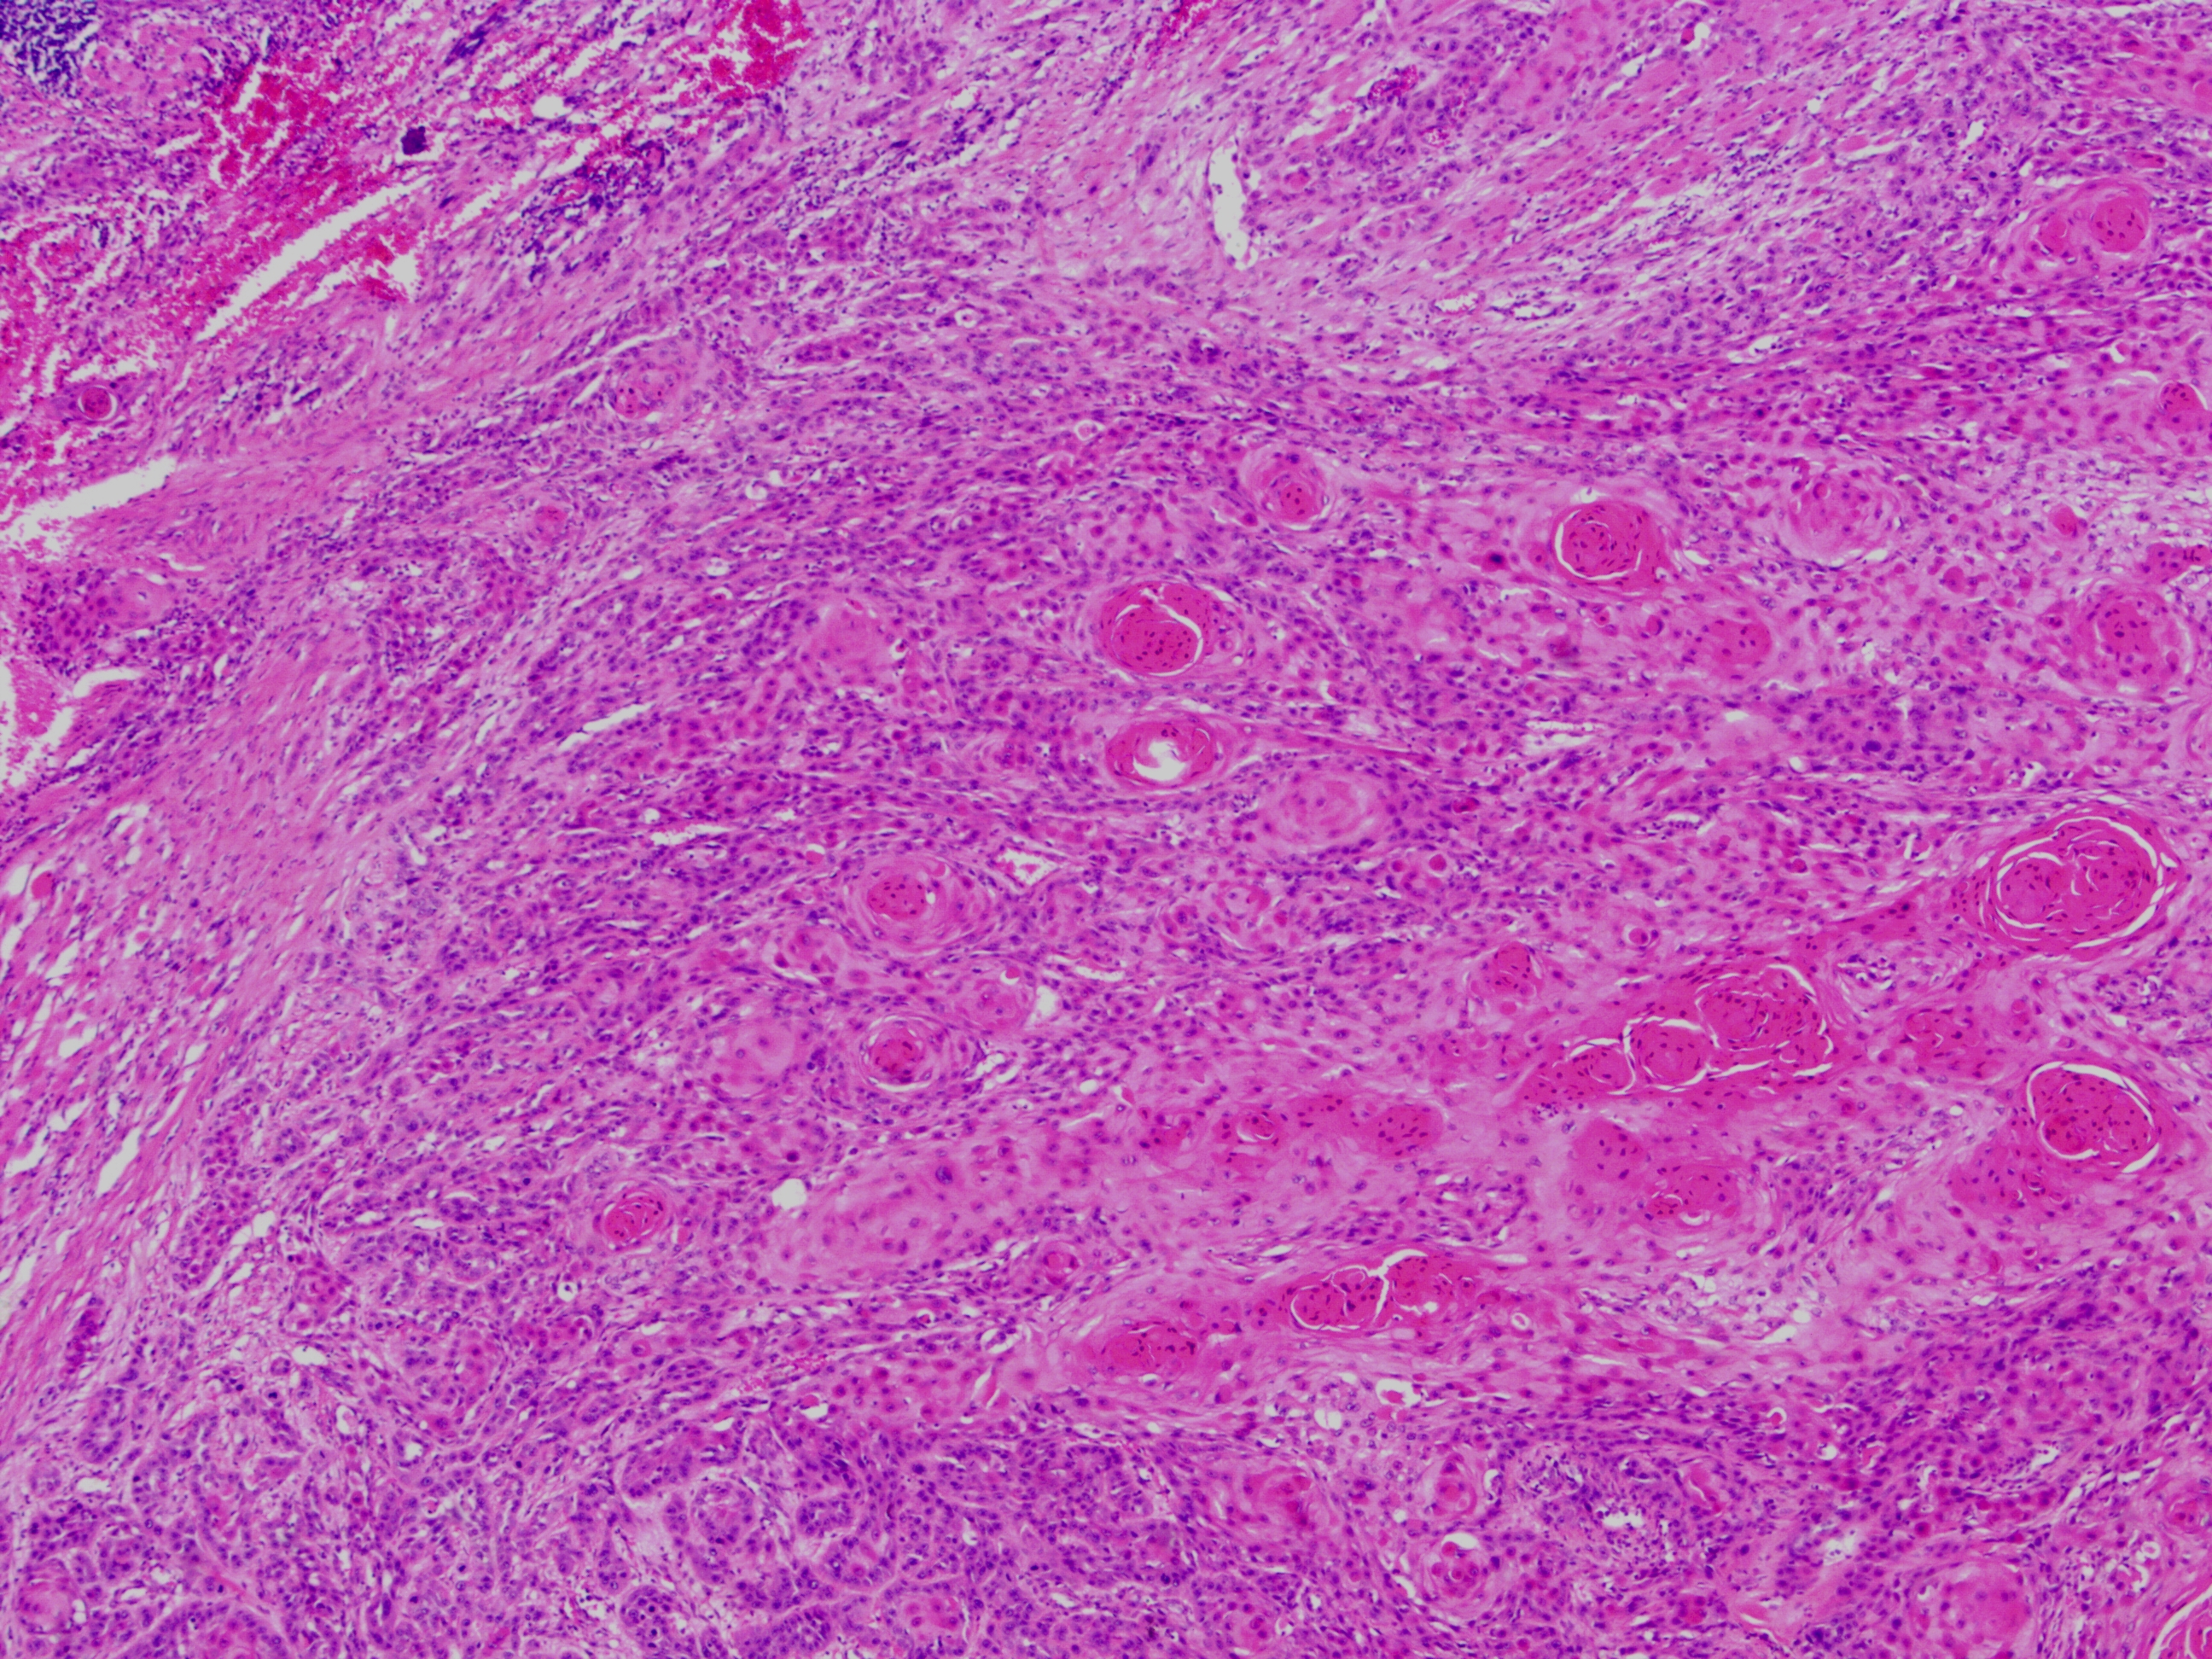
Image 1: H&E stain, 4× objective.
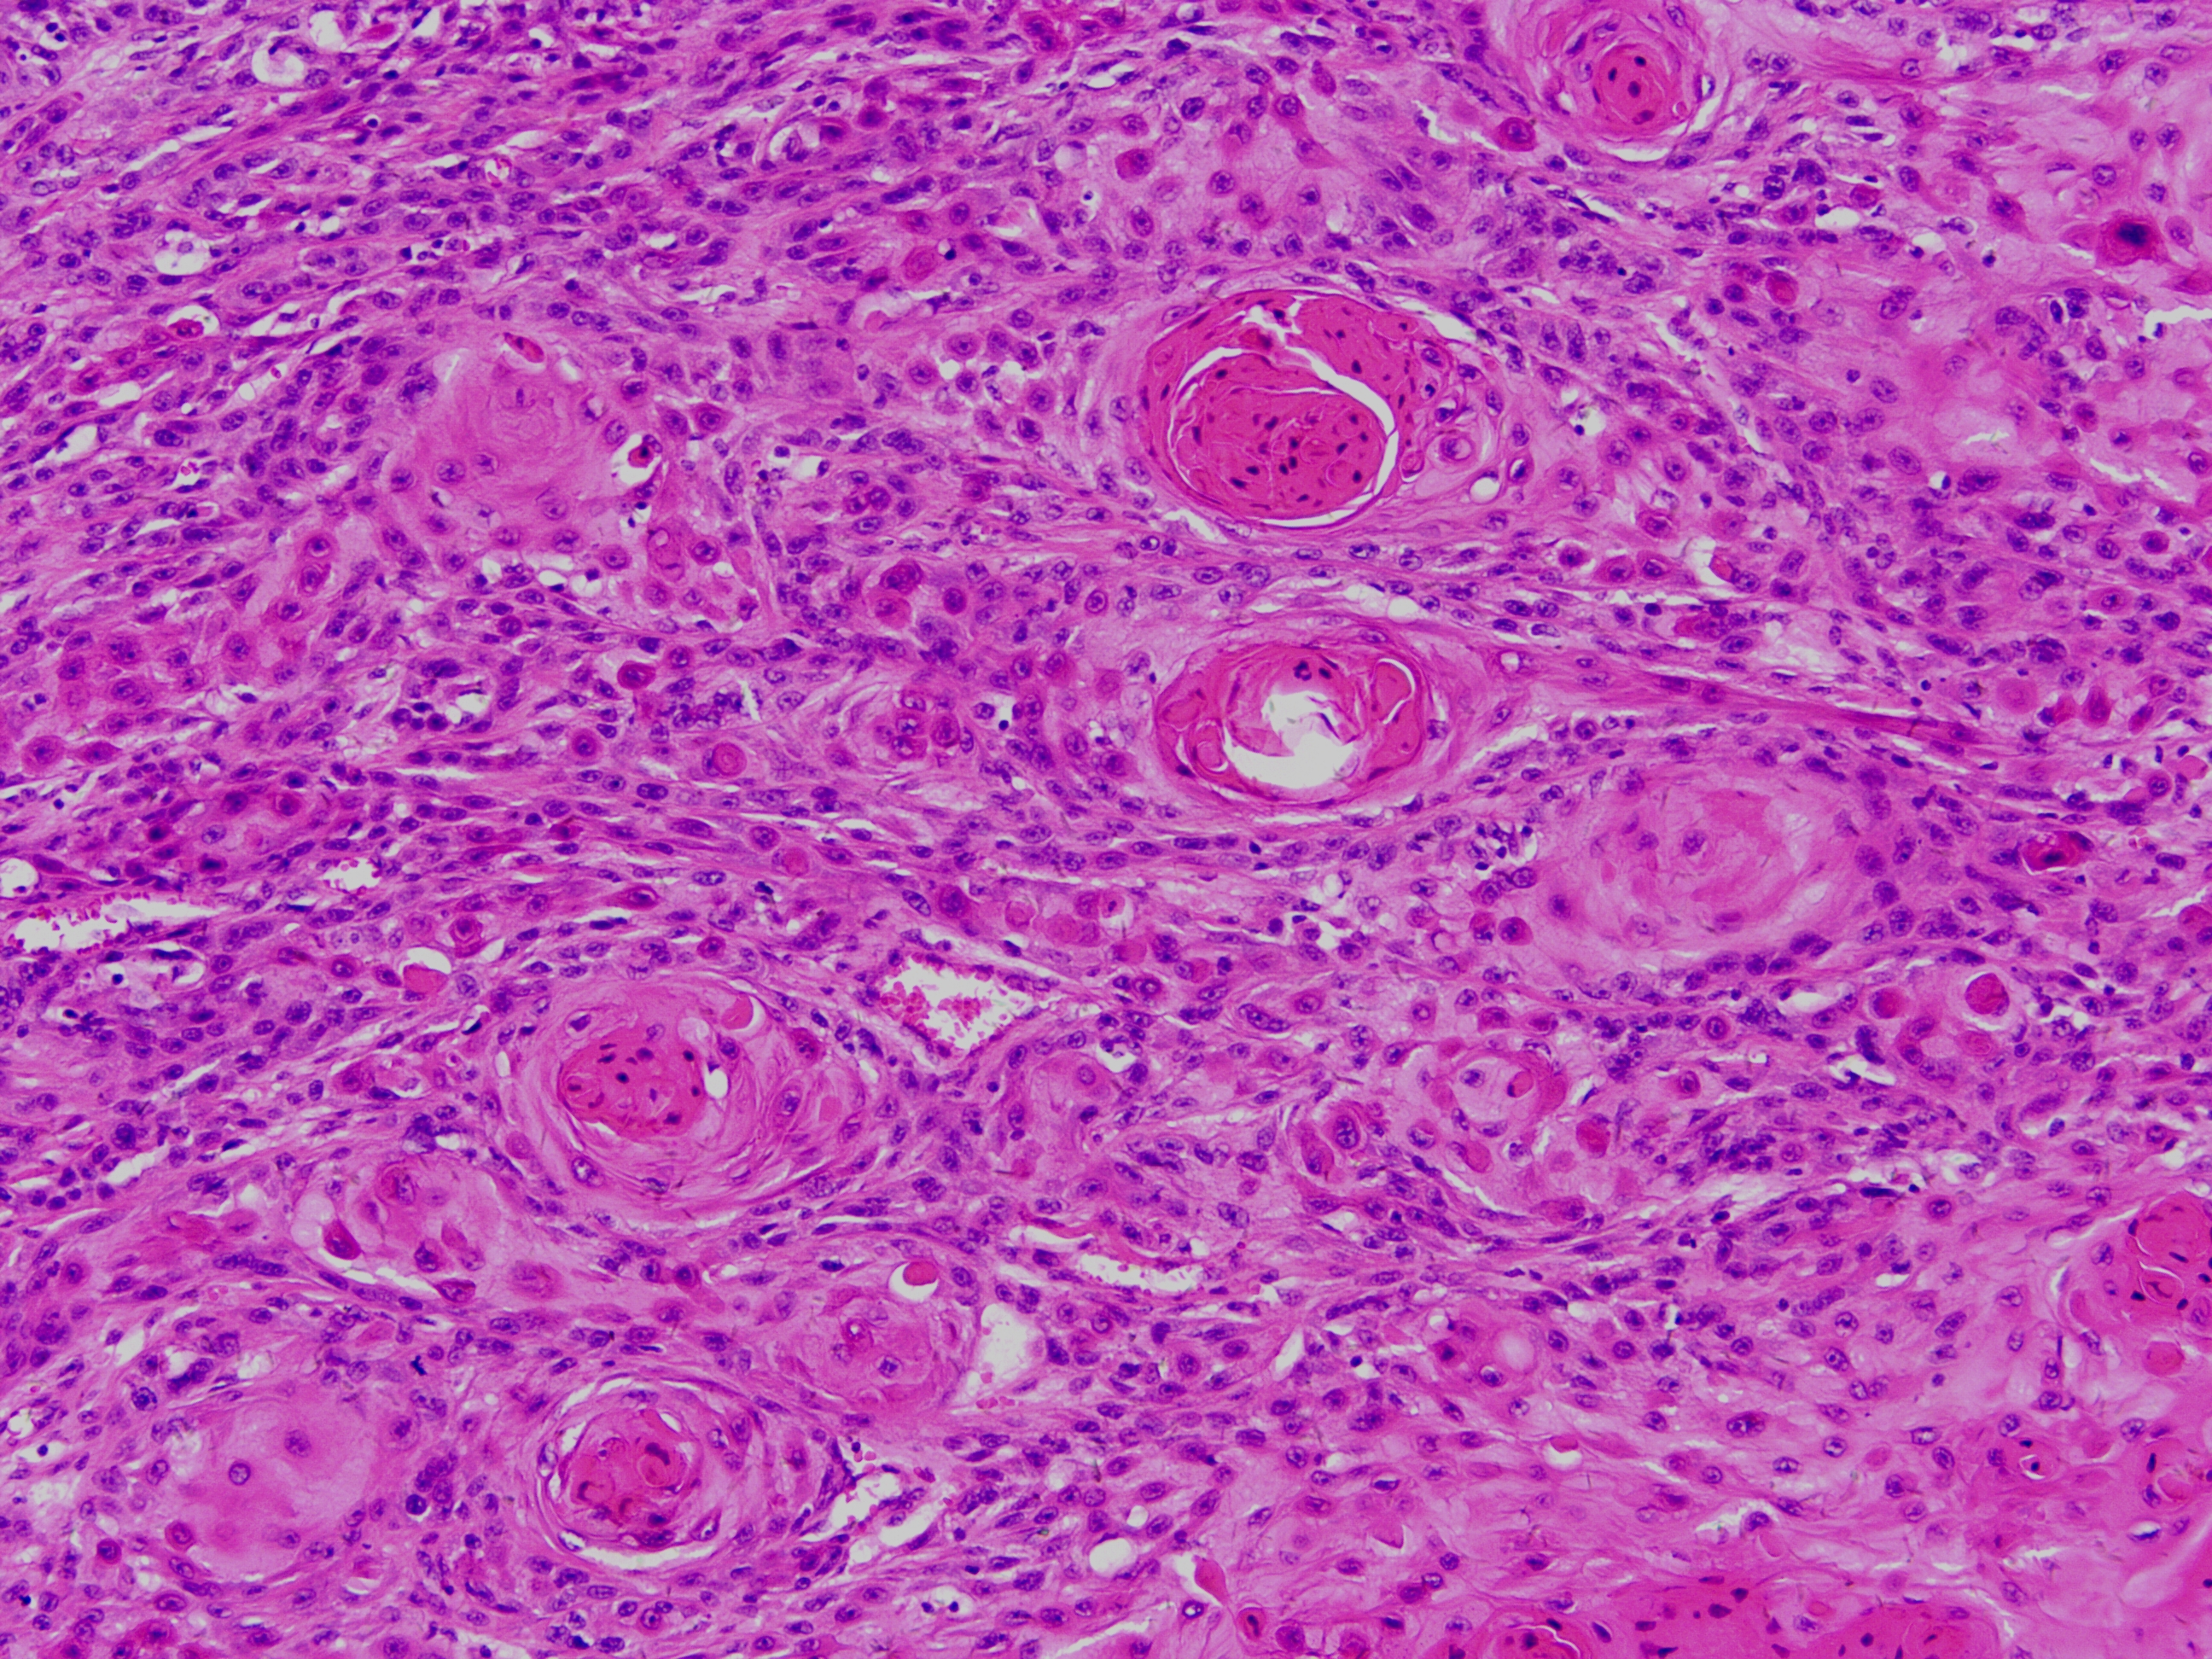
Image 2: H&E stain, 10× objective.
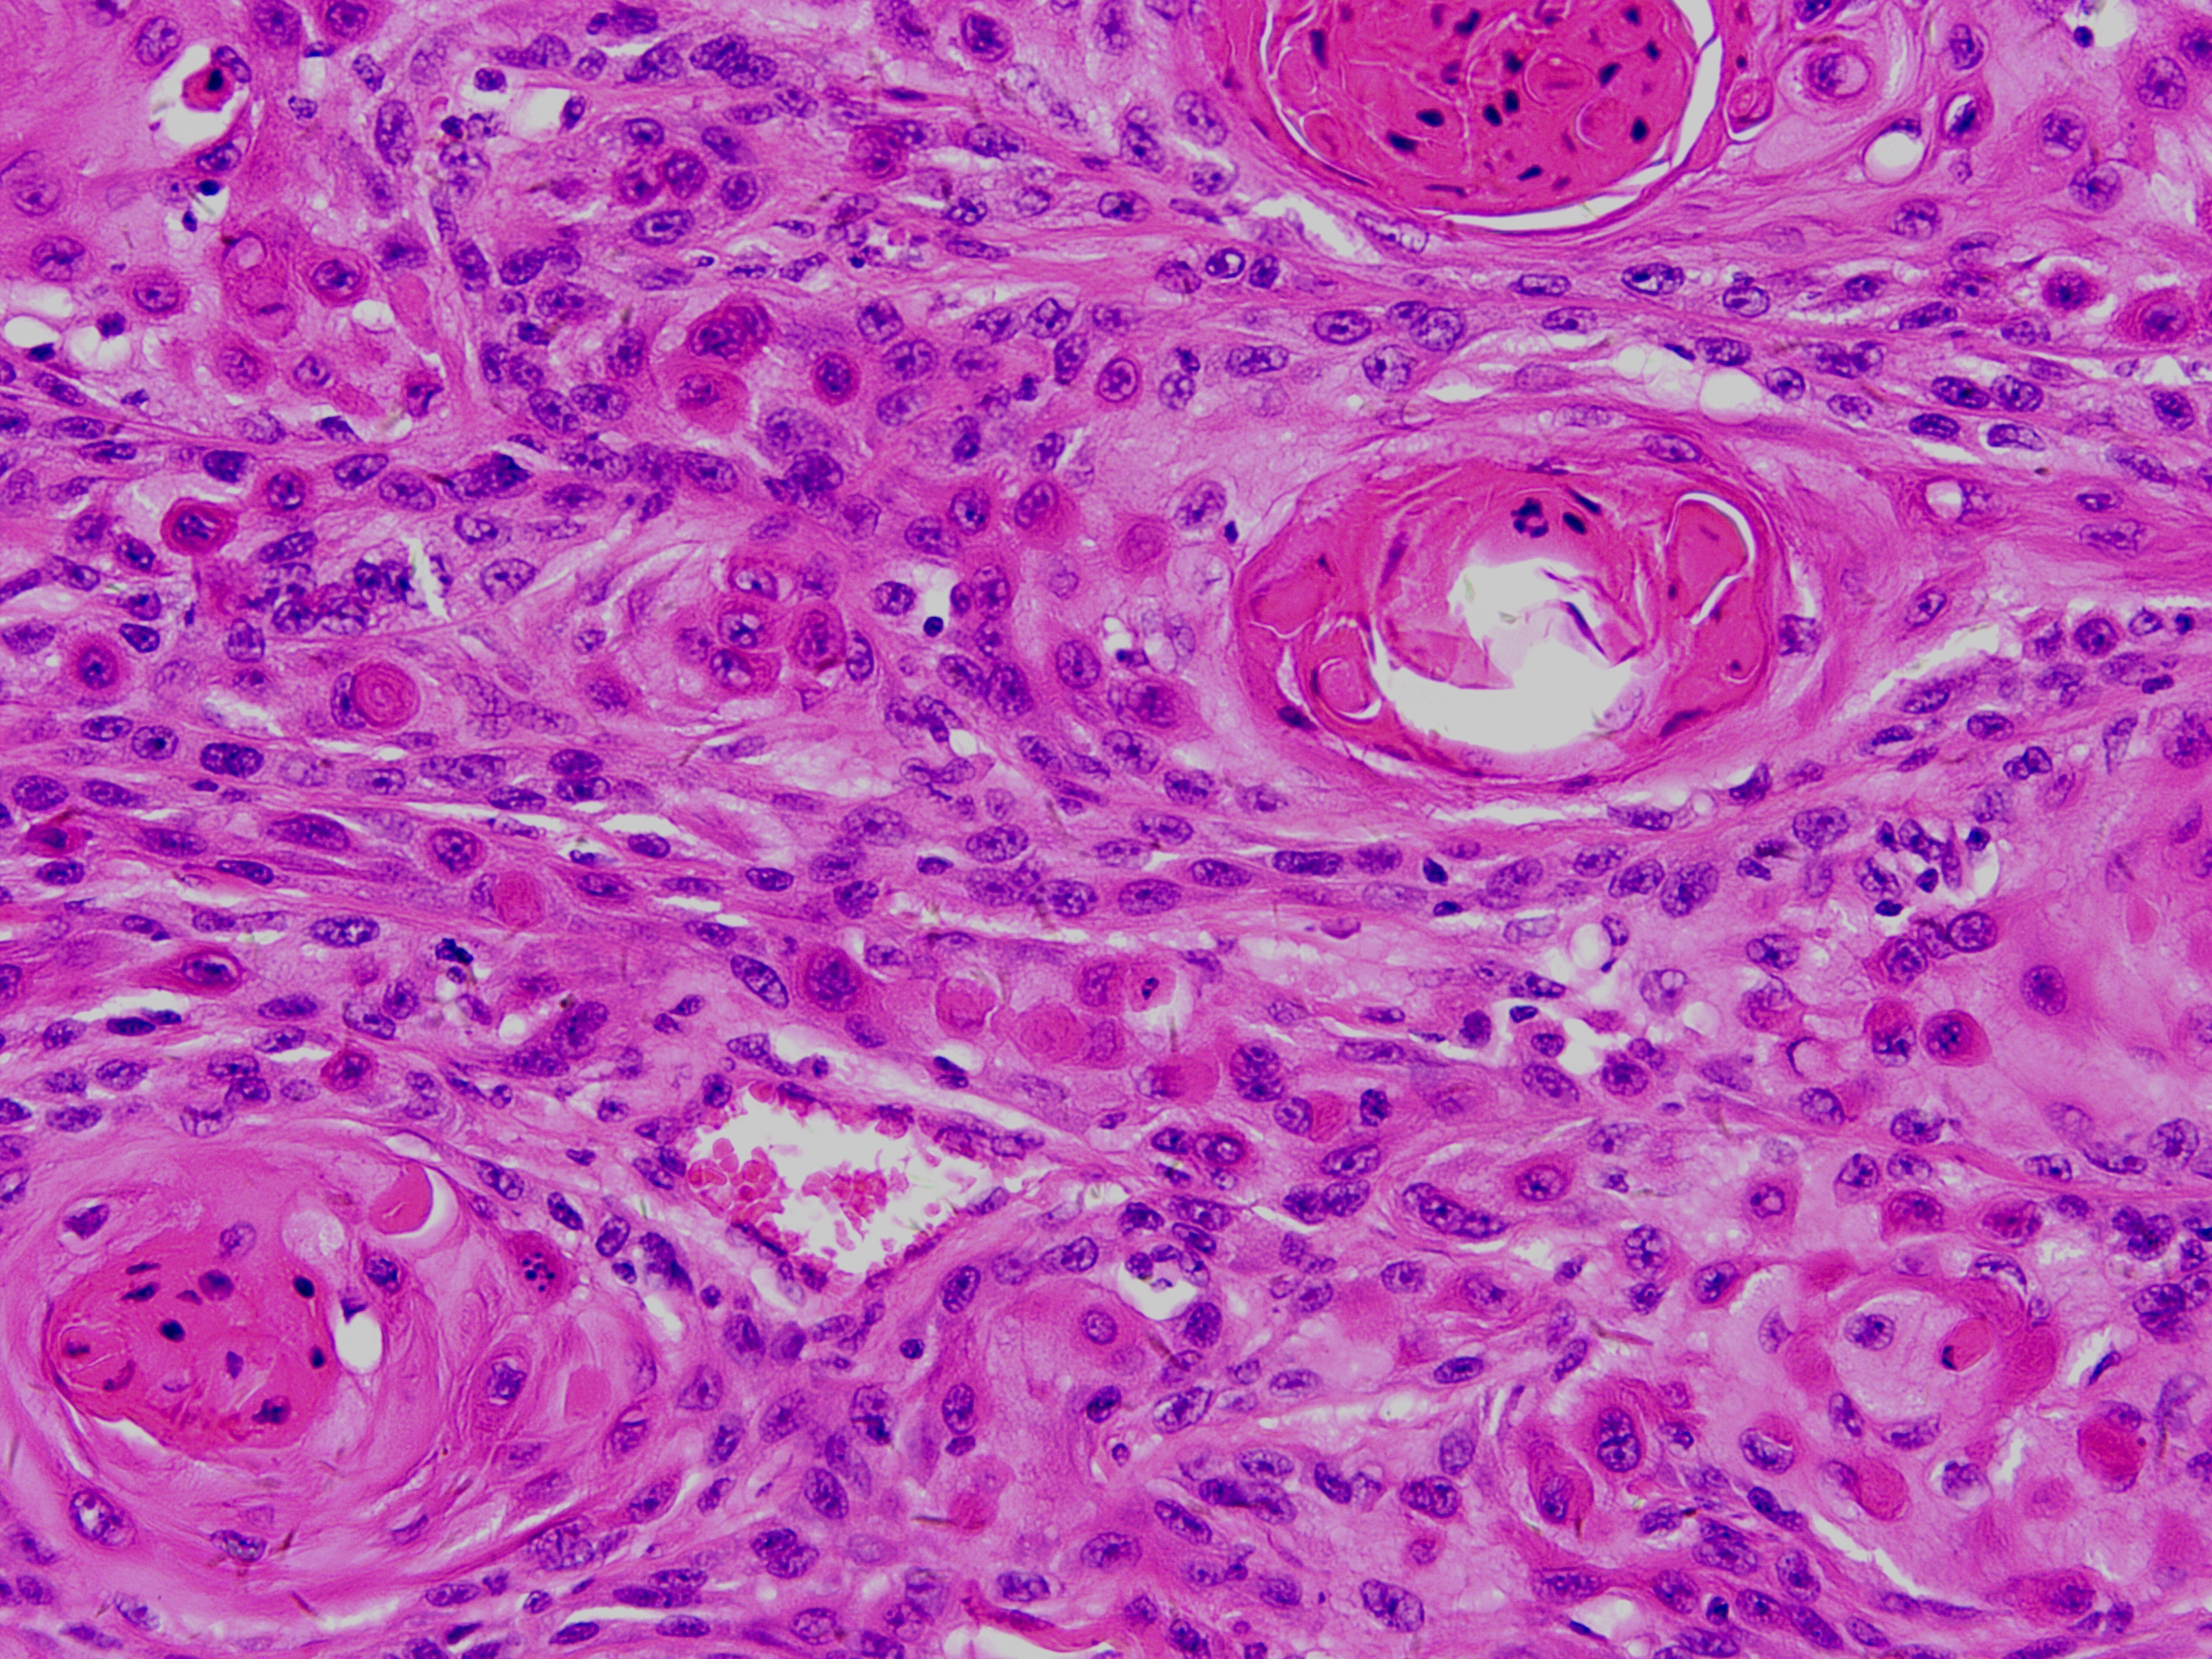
Image 3: H&E stain, 20× objective.
Paraffin section from the gingiva or jaw, H&E: three views of one area from the core of the tumor.
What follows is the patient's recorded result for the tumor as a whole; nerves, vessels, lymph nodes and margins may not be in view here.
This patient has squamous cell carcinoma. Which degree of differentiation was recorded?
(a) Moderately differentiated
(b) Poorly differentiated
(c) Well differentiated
Moderately differentiated (option a).
The record also documents perineural invasion and lymph node metastasis. No evidence of vascular invasion is recorded. The surgical margin was recorded as negative.